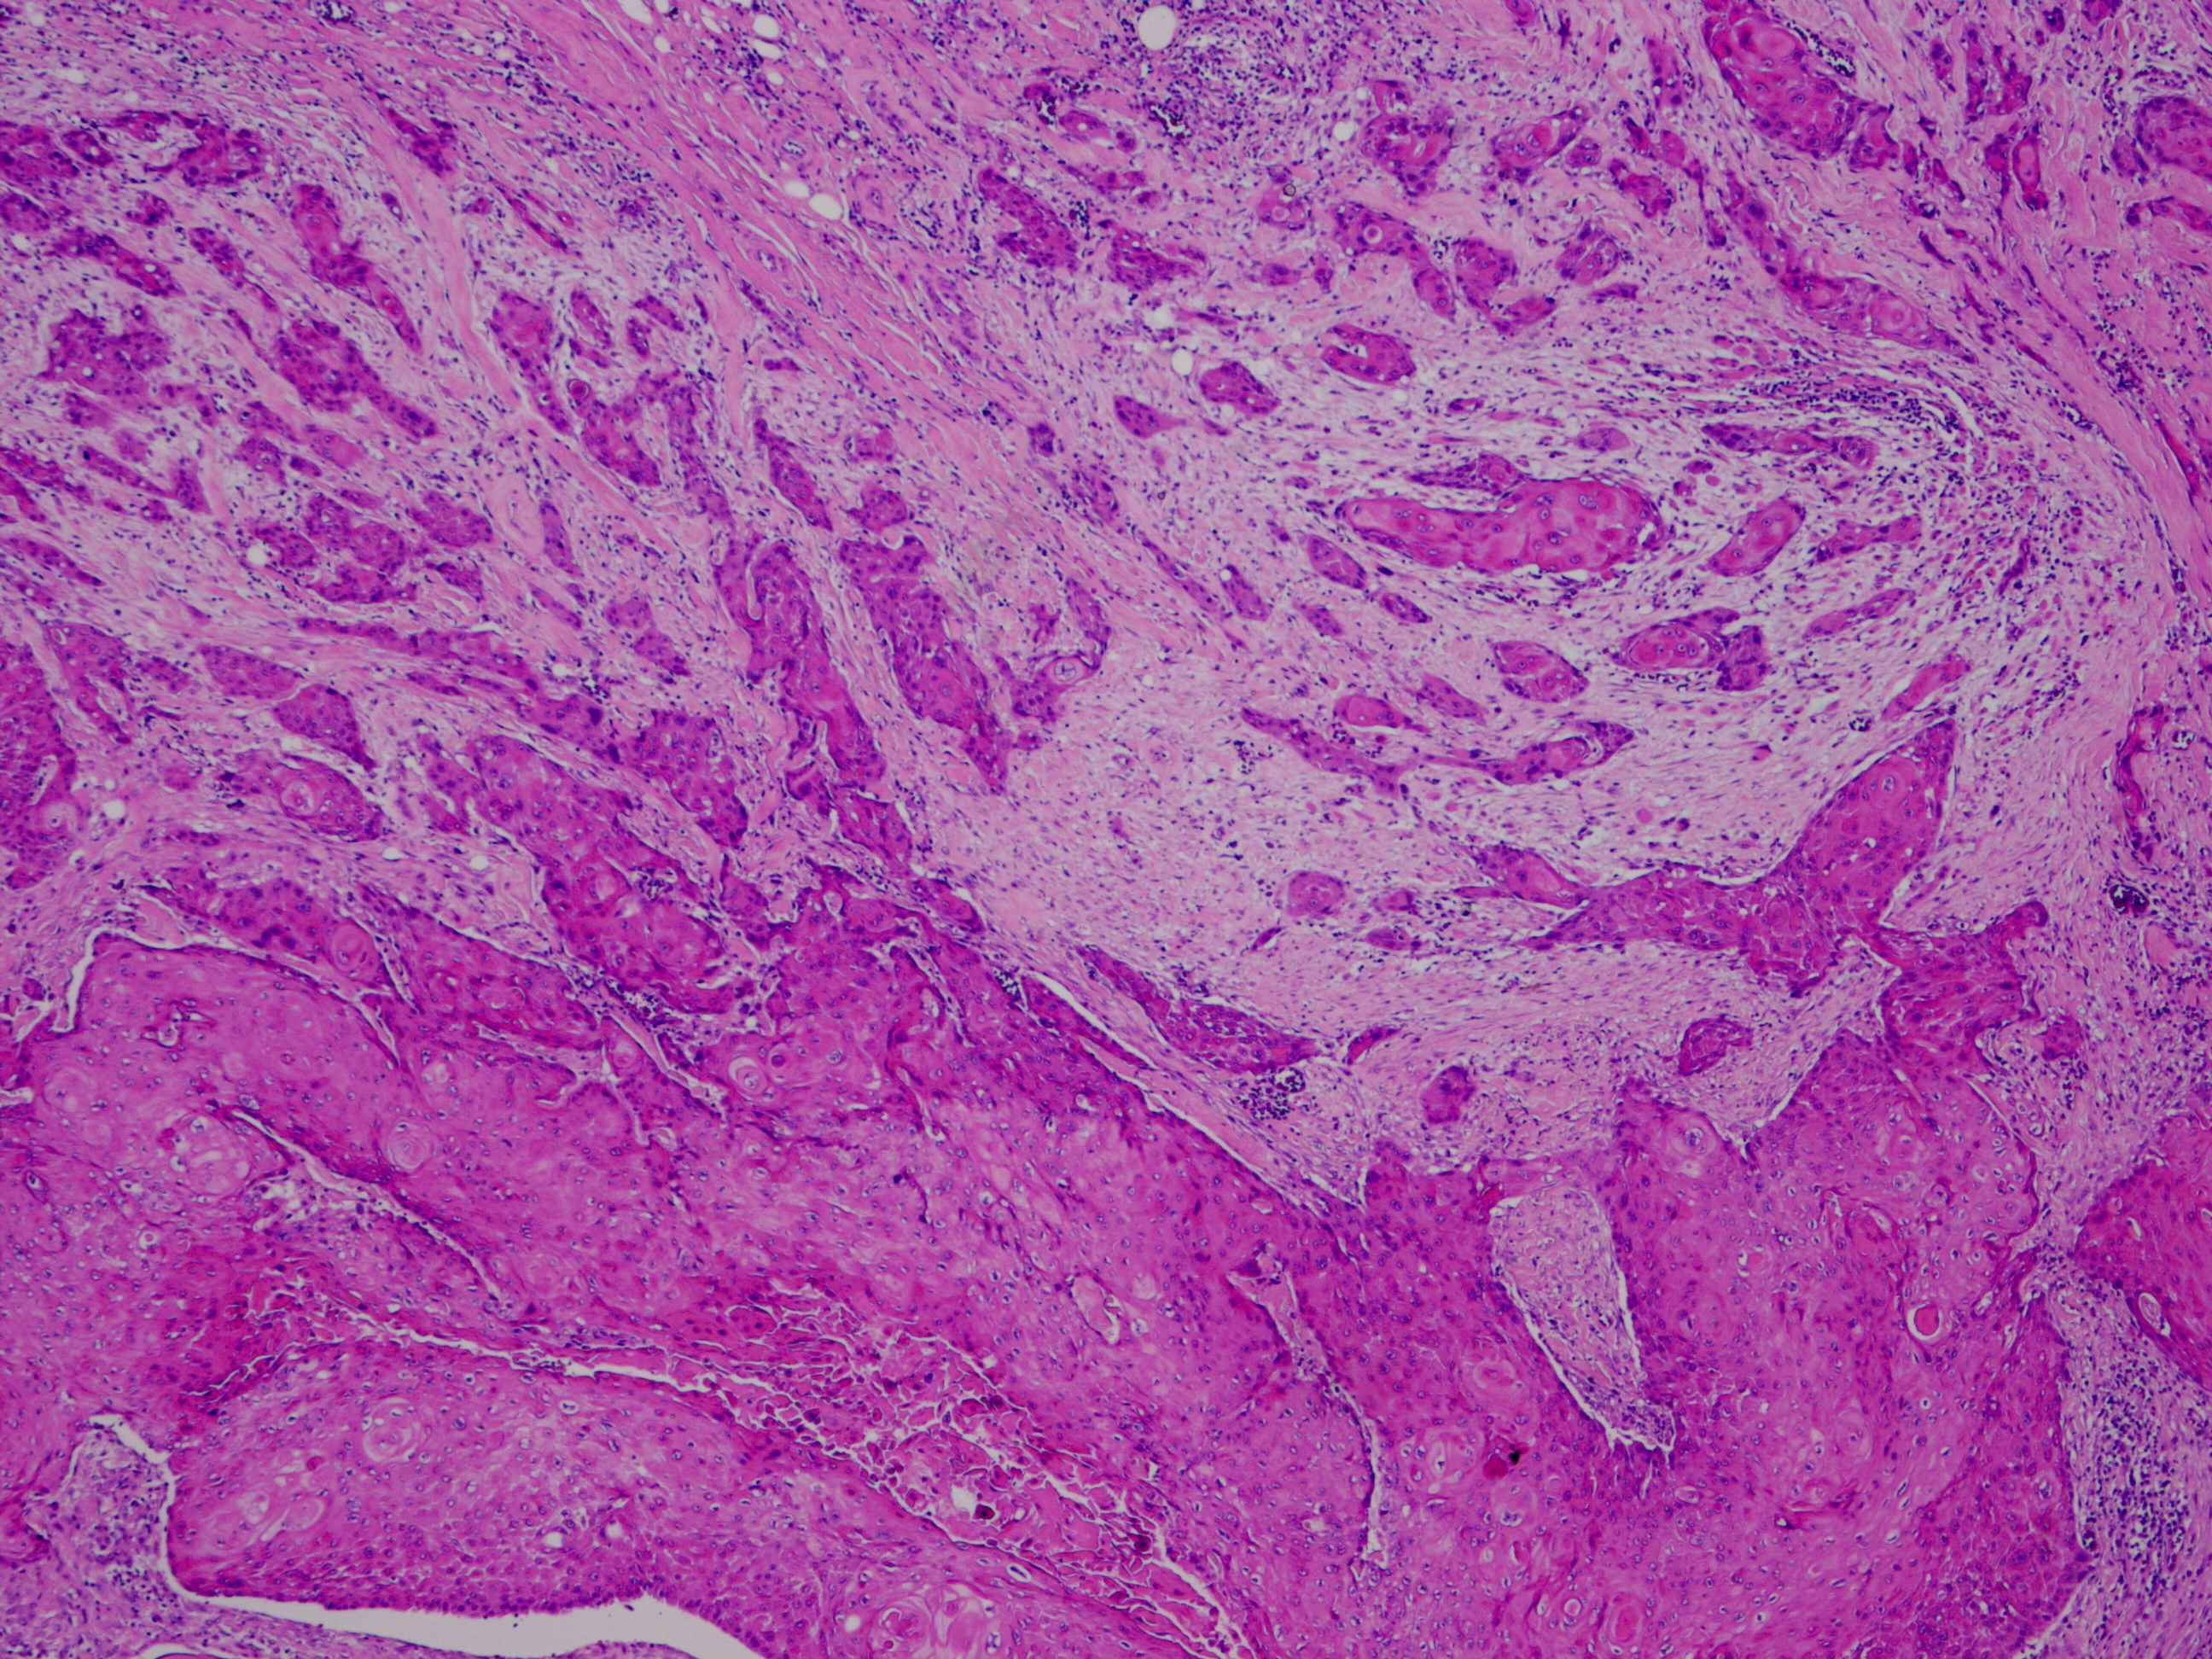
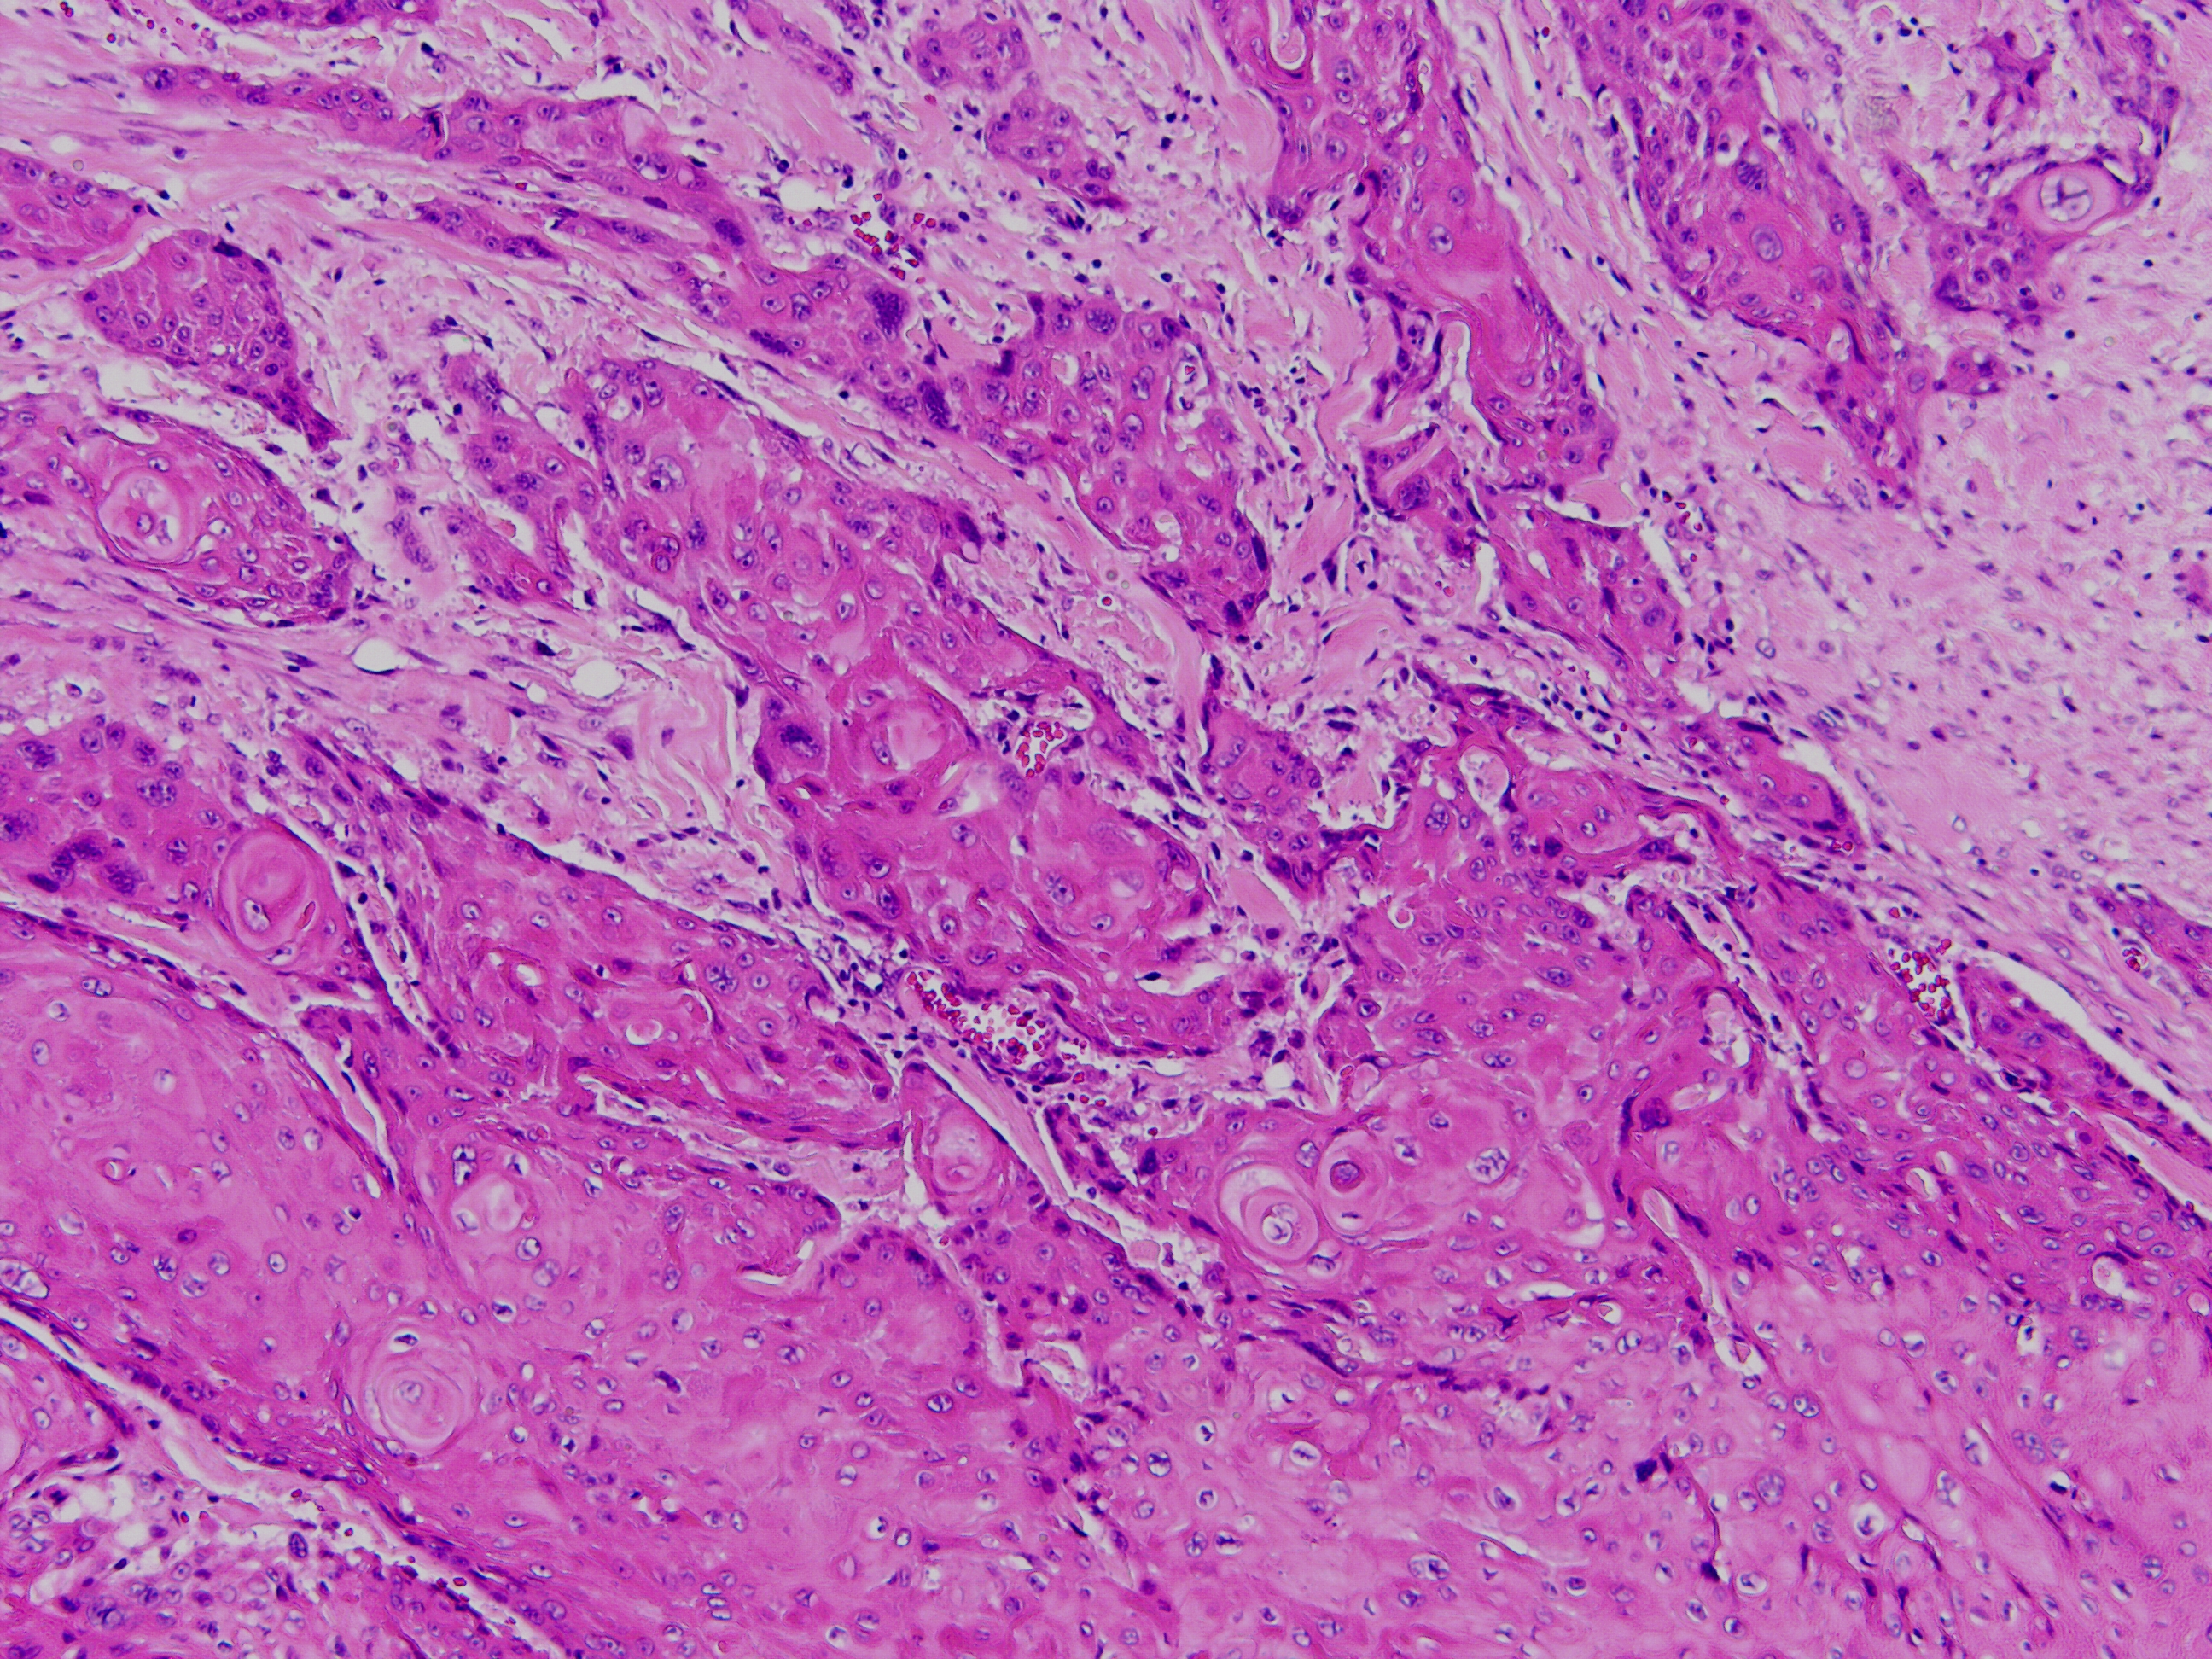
Paraffin section from the gingiva or jaw, H&E: two microscope photos from the core of the tumor at ×40 and ×100, in that order.
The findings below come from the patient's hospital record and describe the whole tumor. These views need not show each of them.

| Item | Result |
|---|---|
| Diagnosis | squamous cell carcinoma |
| Histologic grade | moderately differentiated |
| Vascular invasion | not recorded |
| Perineural invasion (PNI) | recorded |
| Metastasis to head and neck lymph nodes | recorded |
| Surgical margin | clear of tumor |